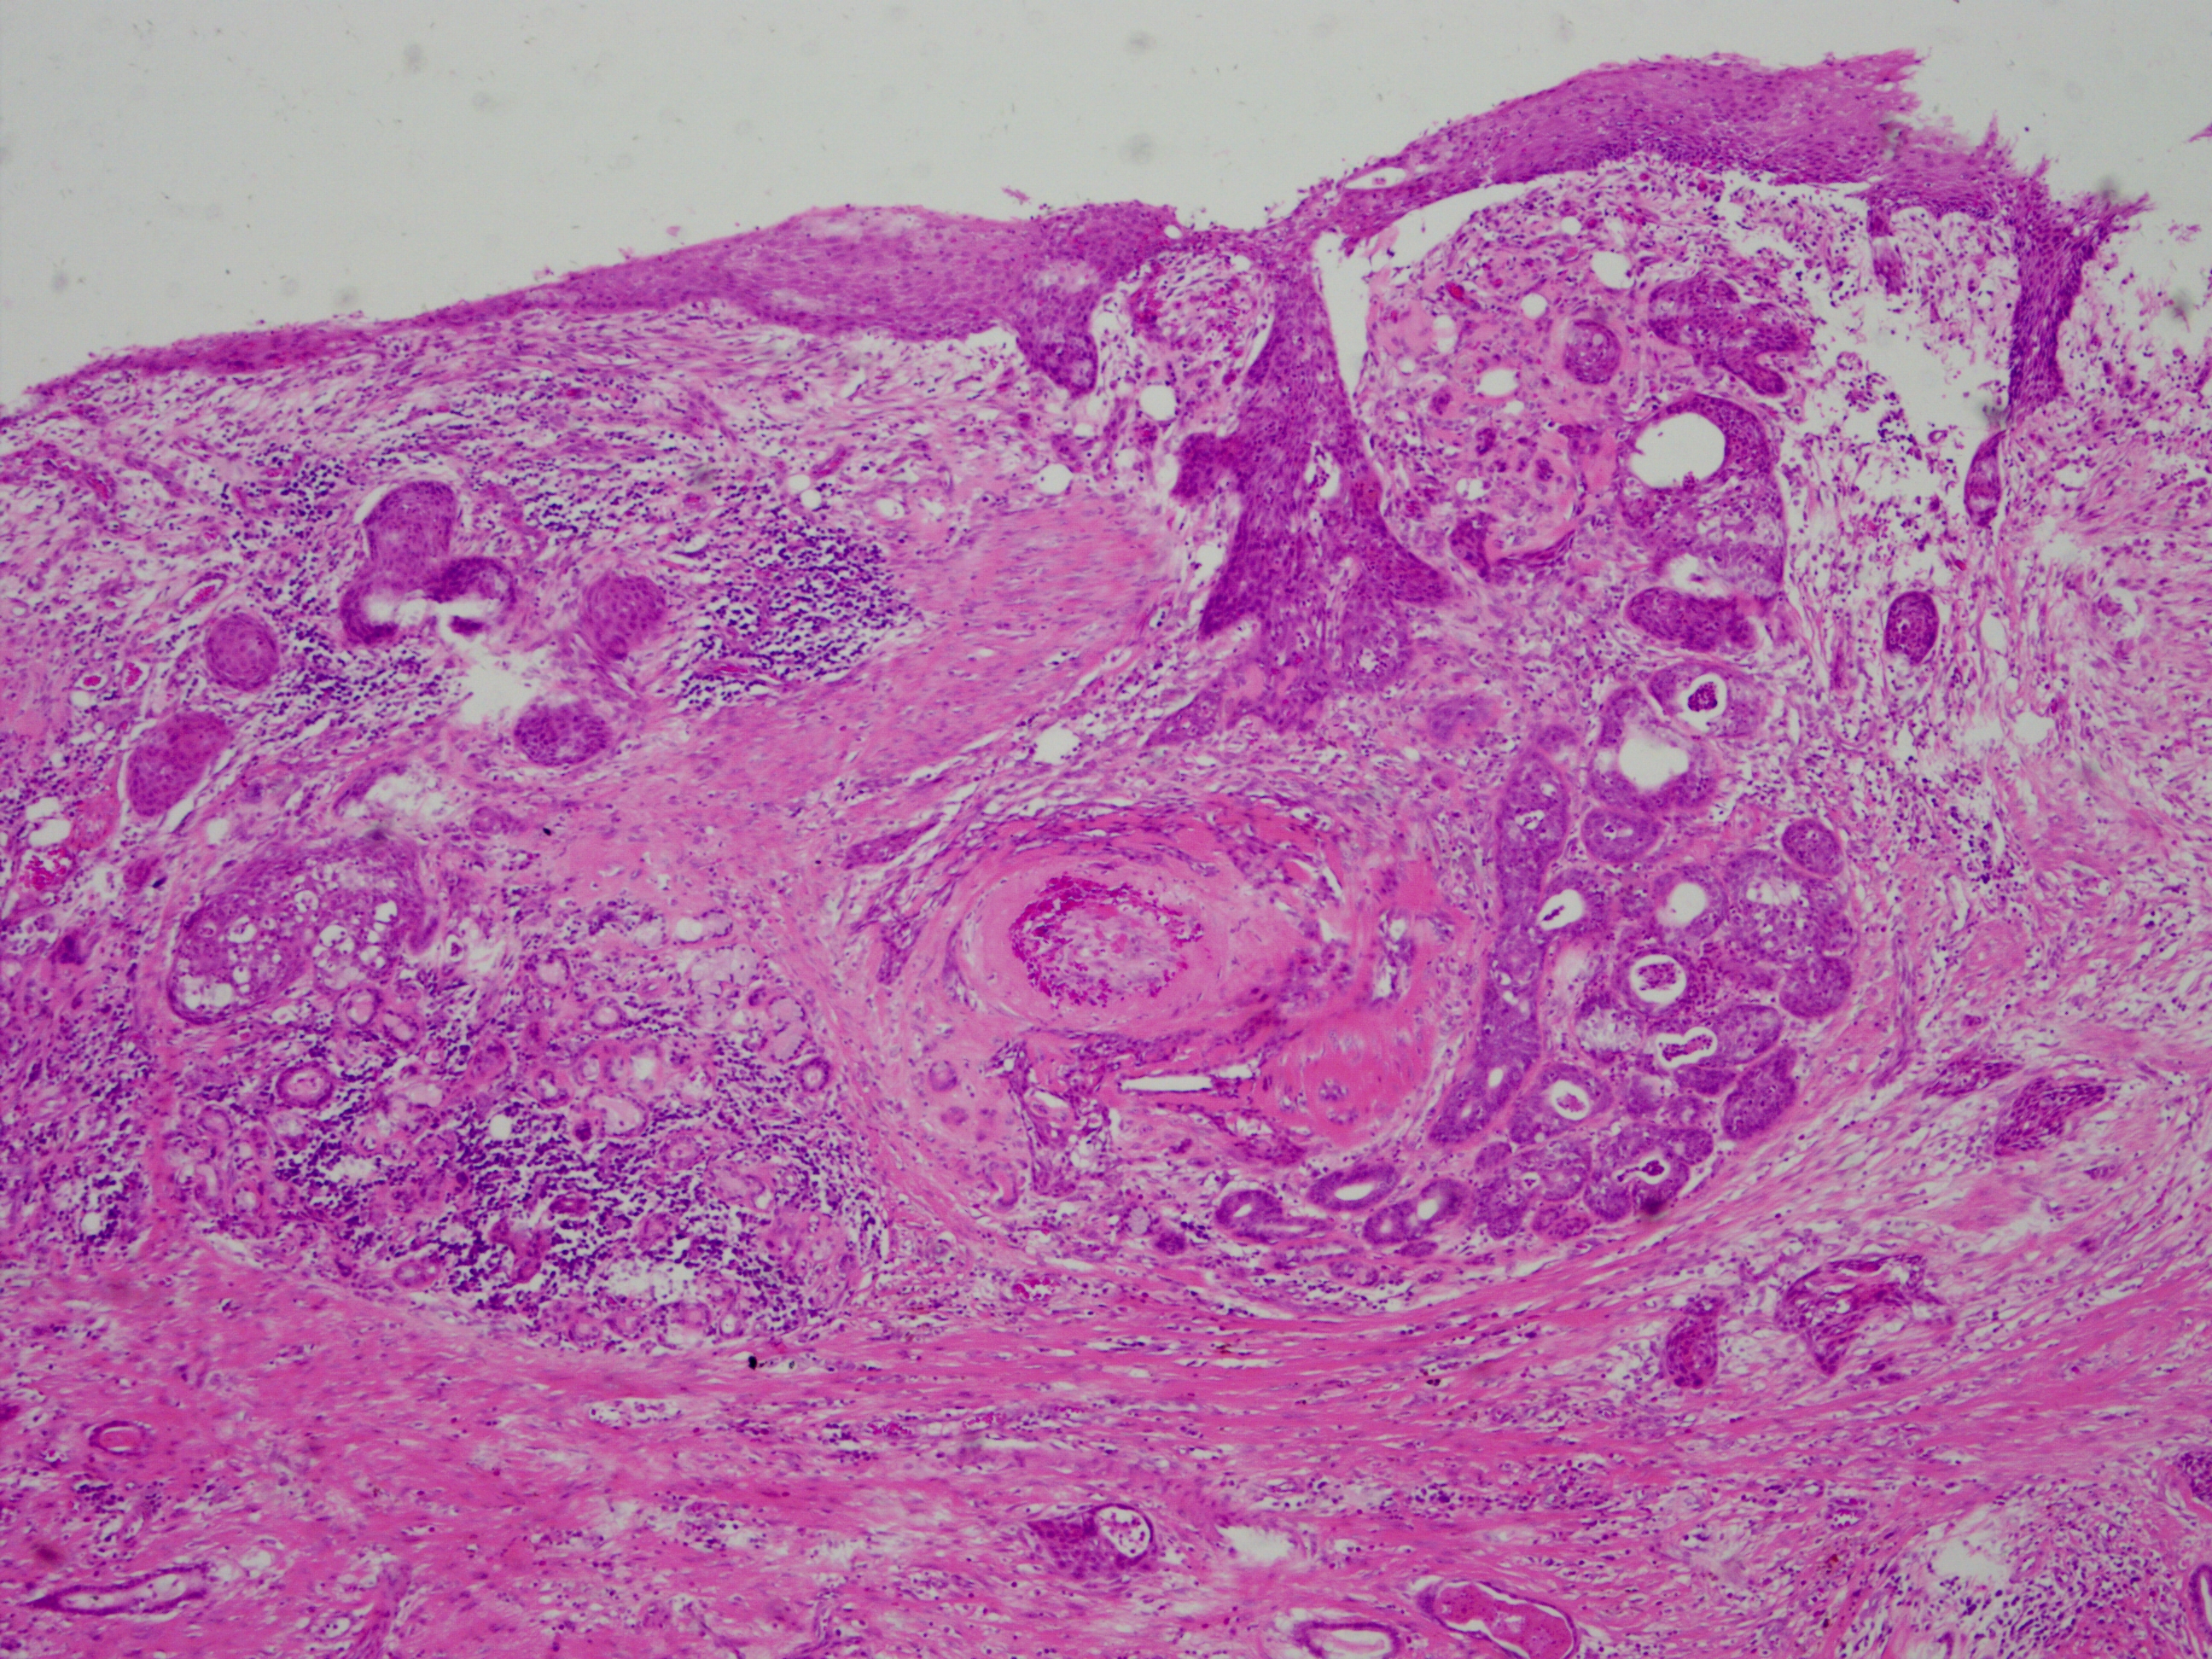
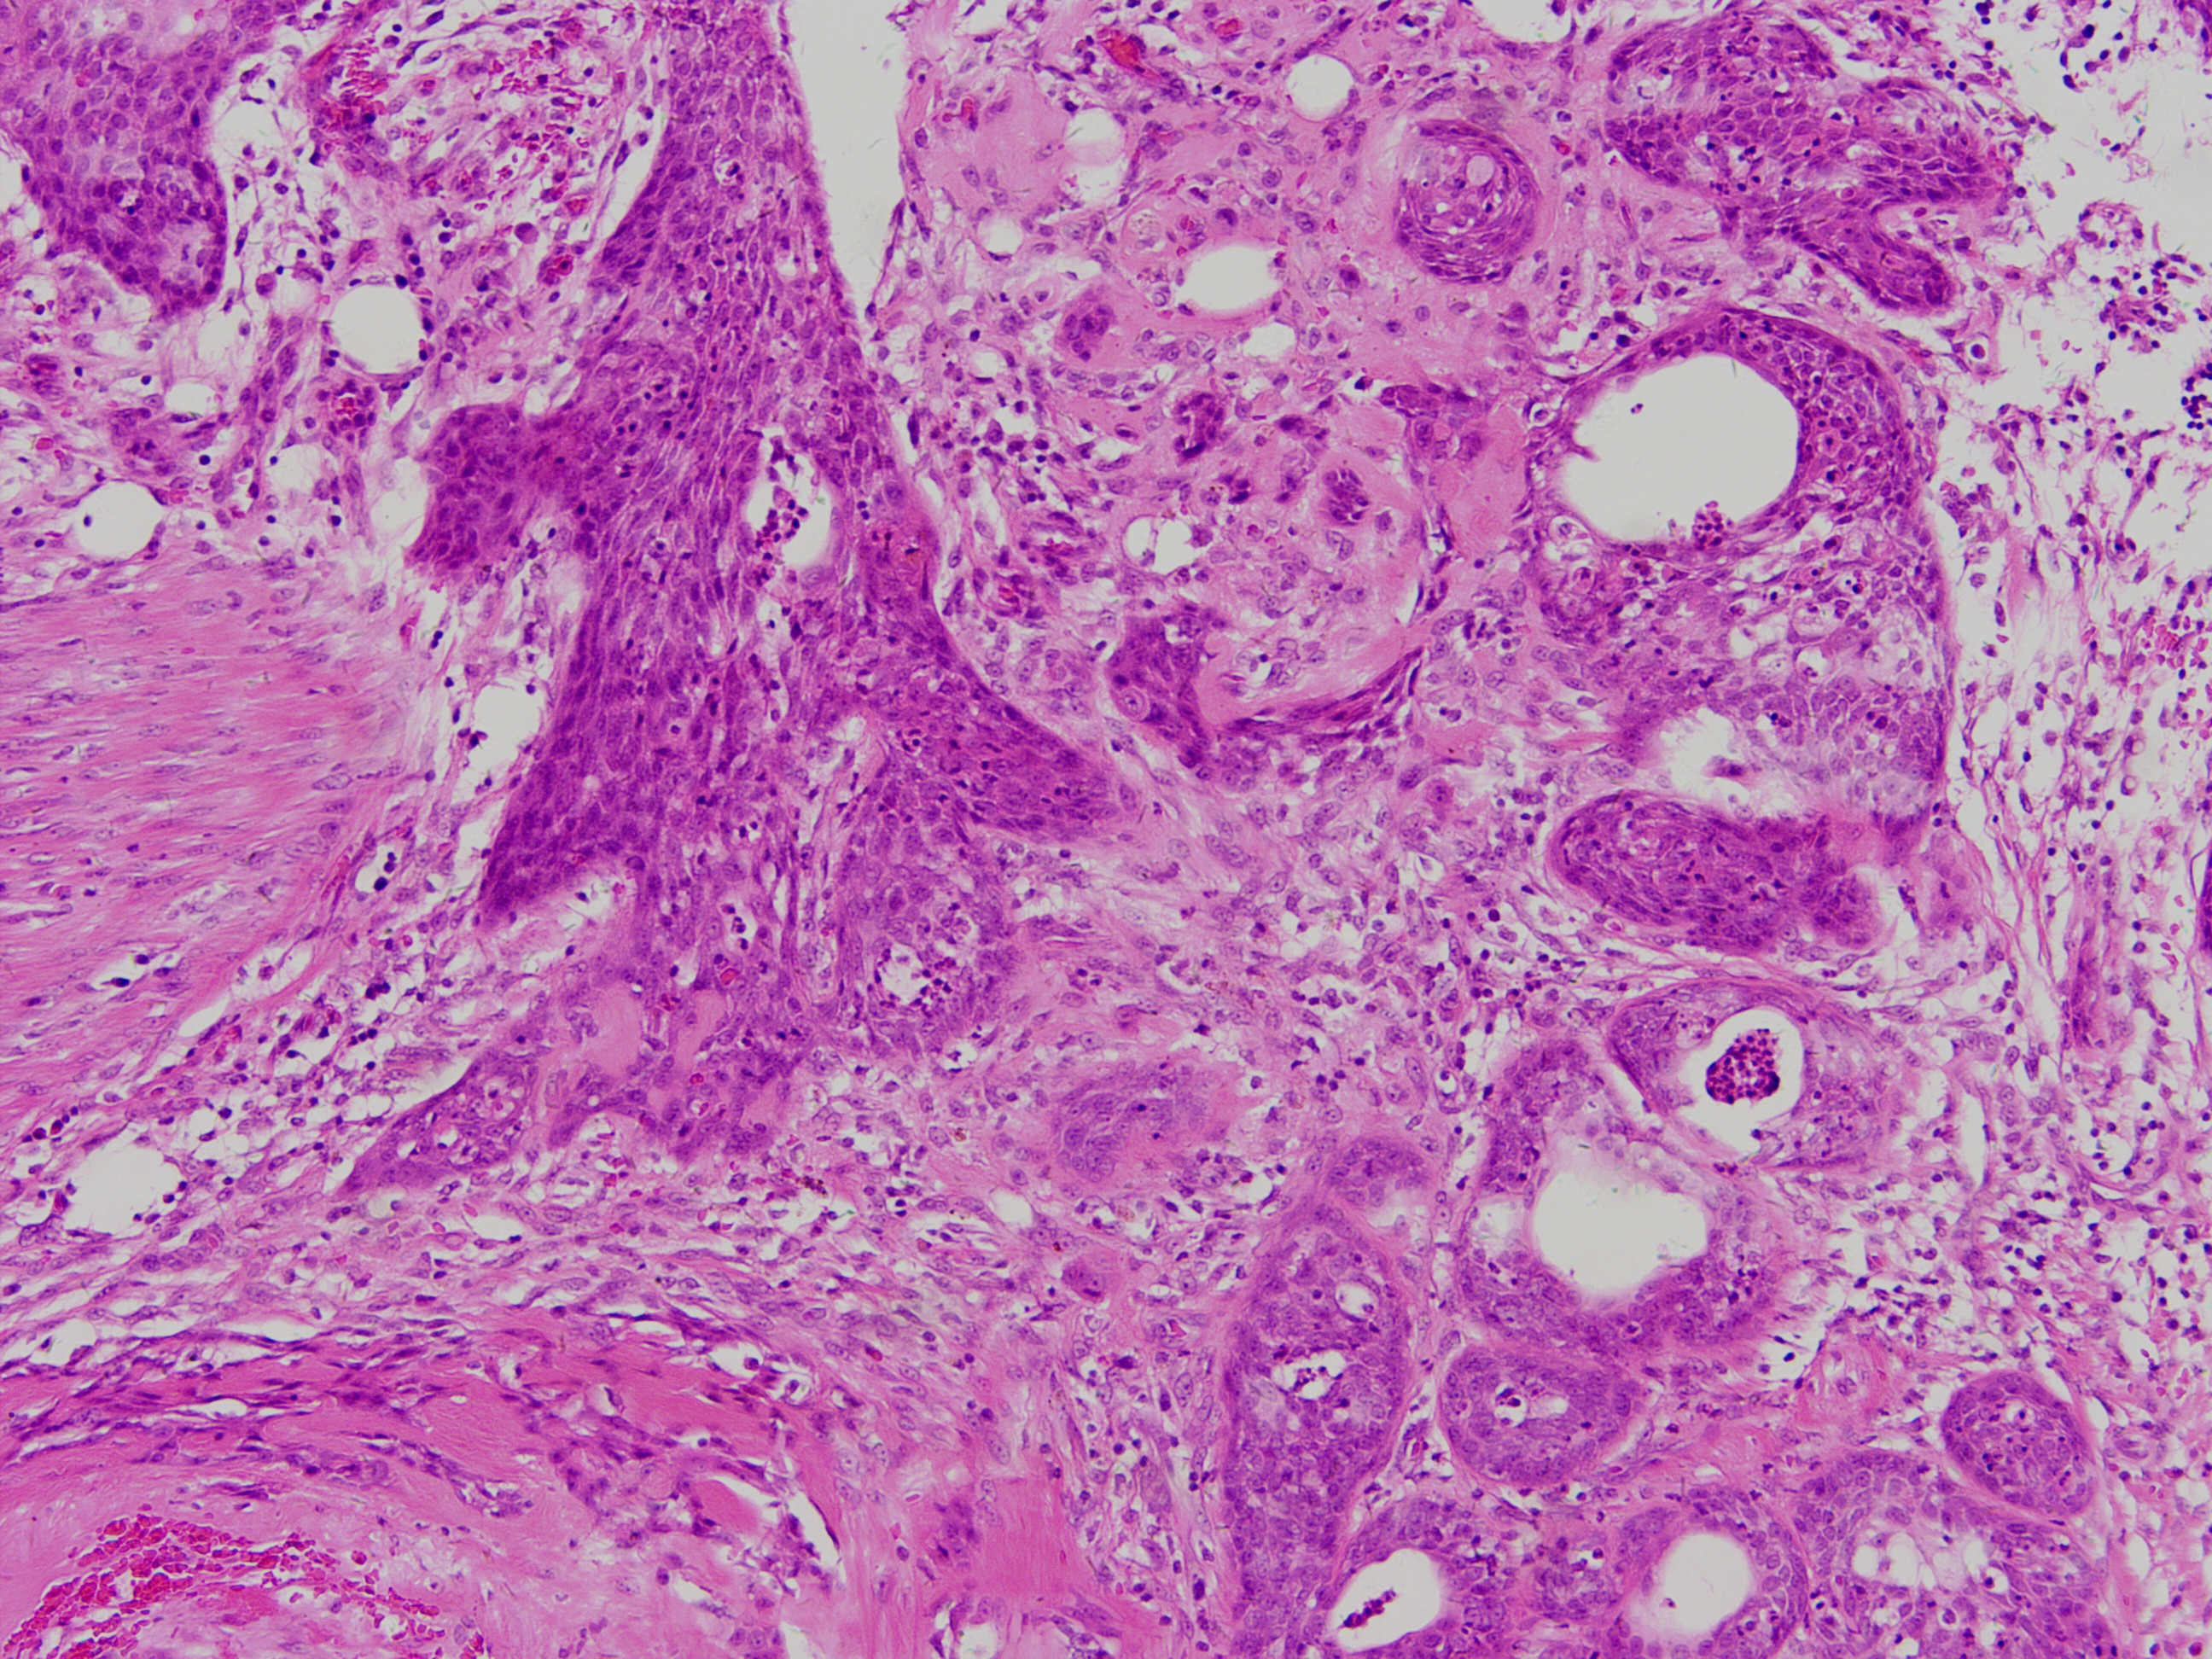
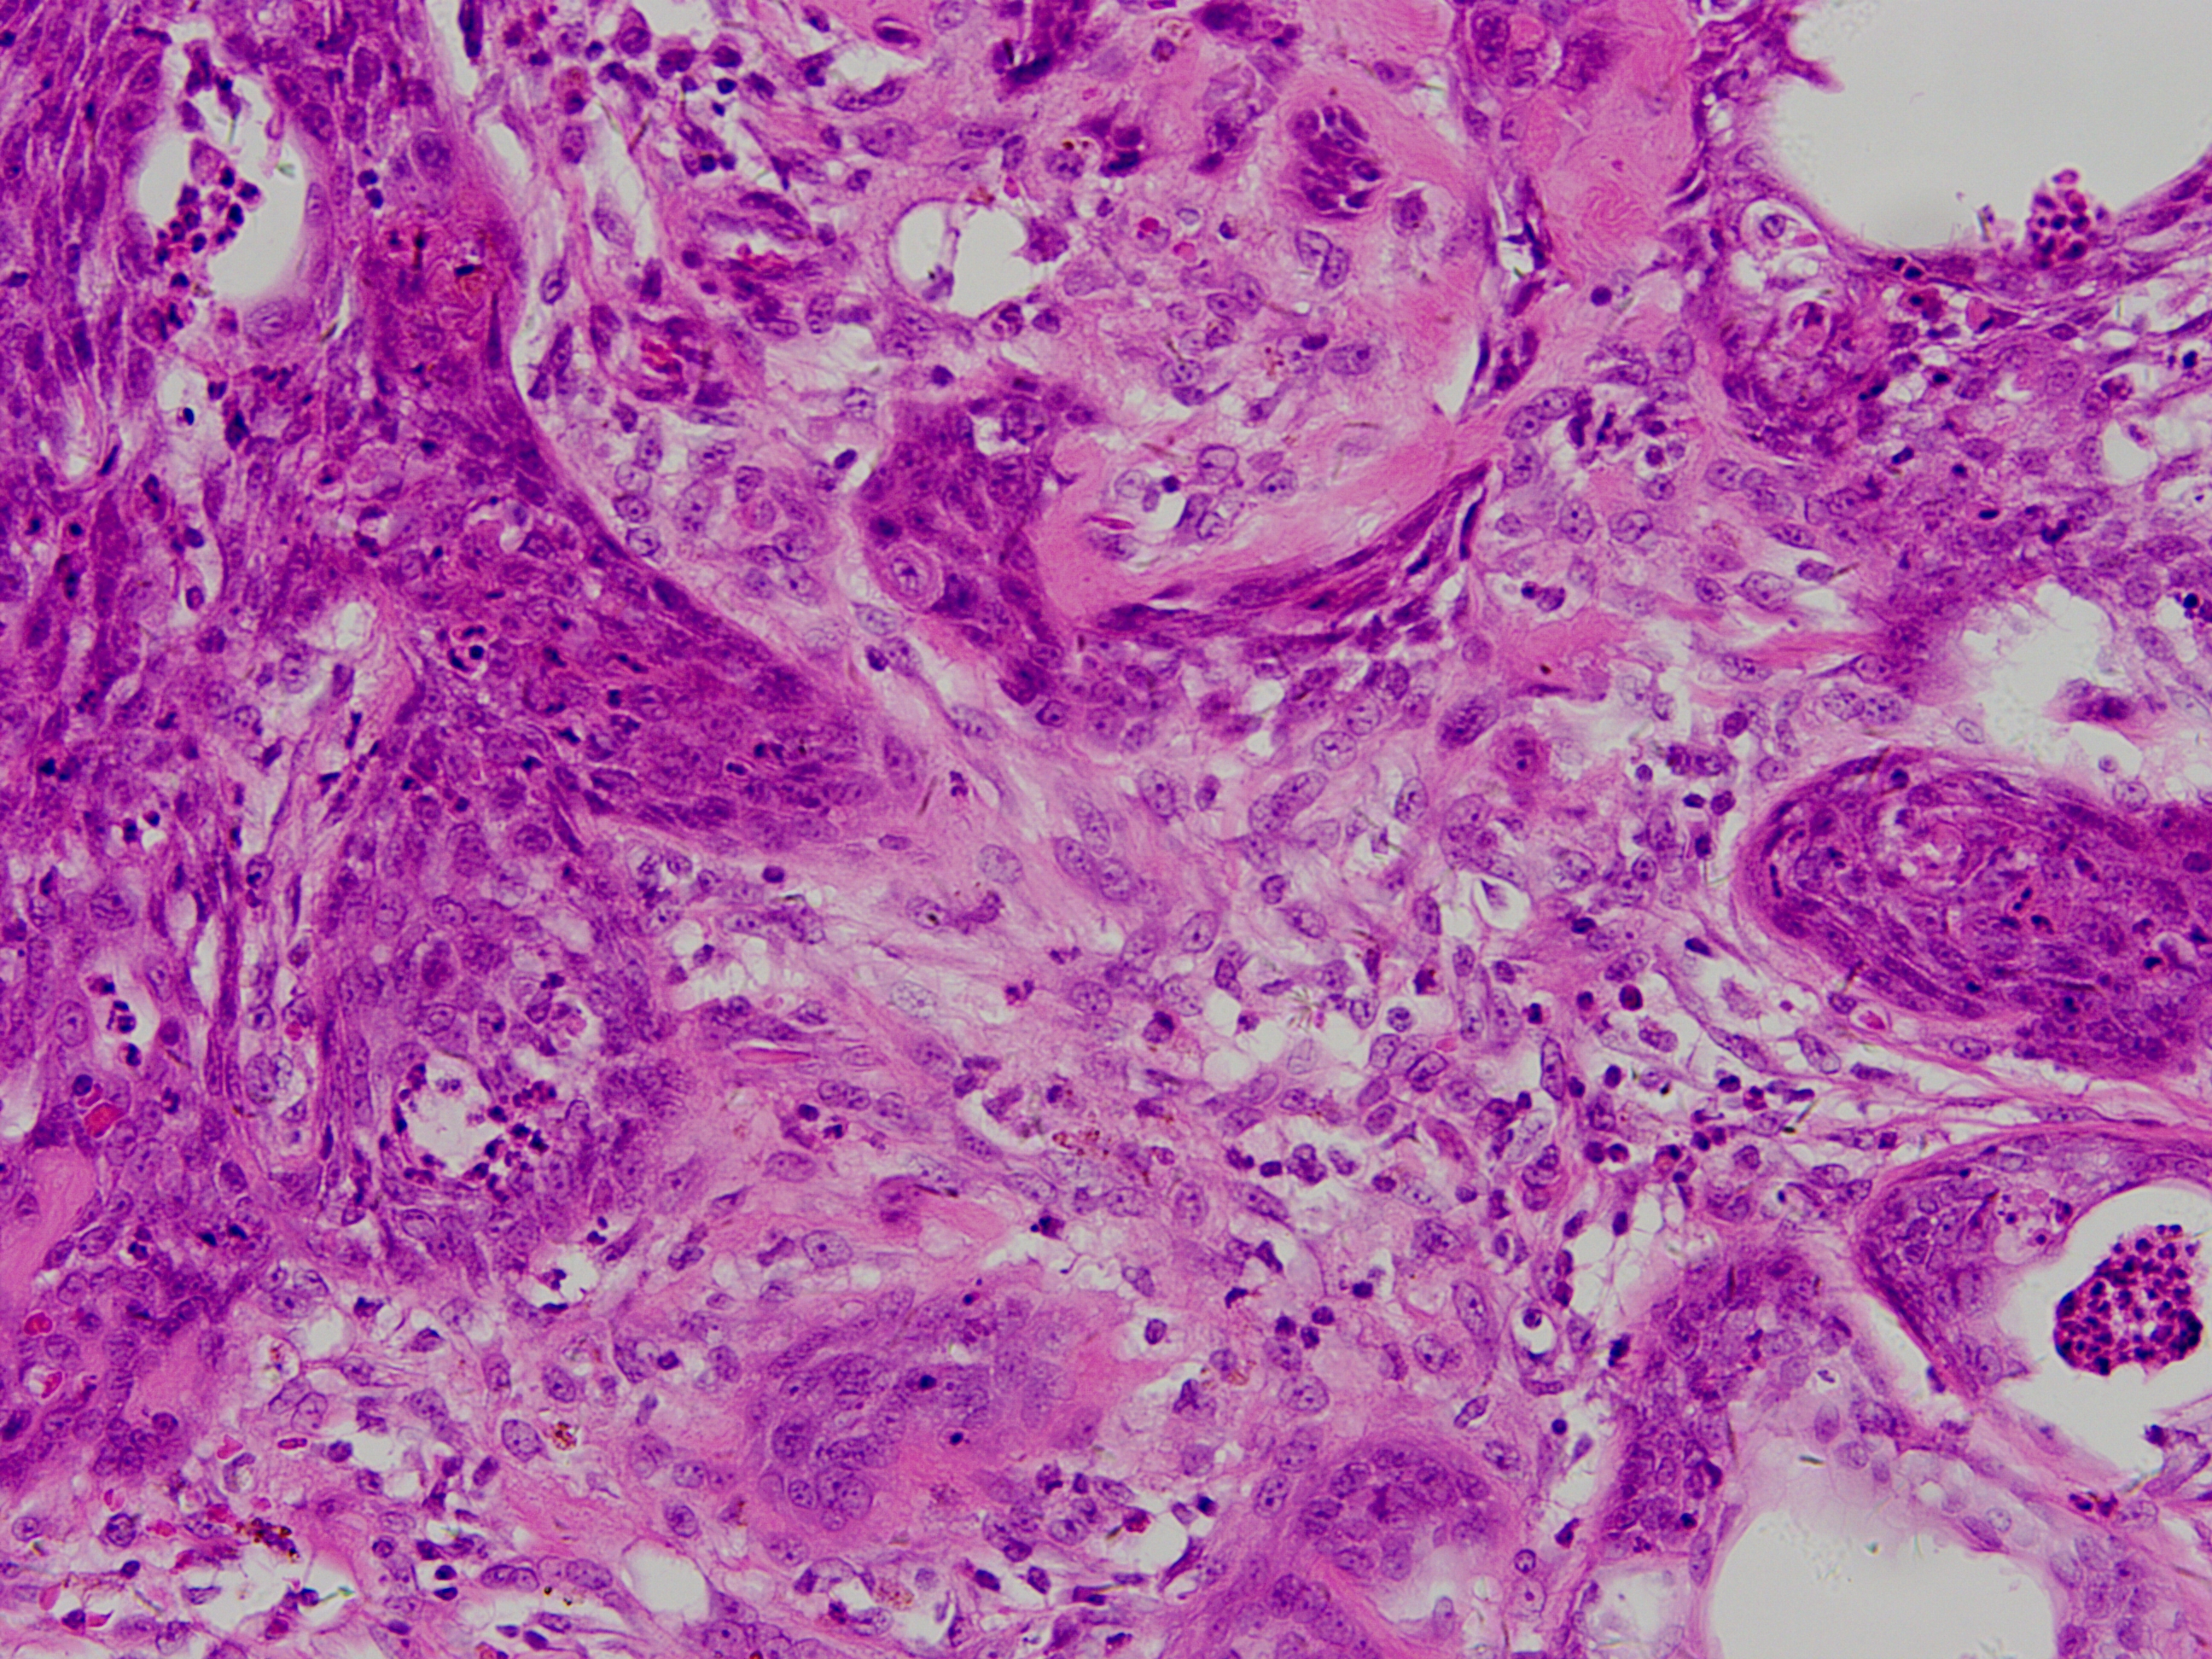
Hematoxylin and eosin section from the oropharynx or palate, with the tumor photographed through the microscope at ×40, ×100 and ×200, in that order.
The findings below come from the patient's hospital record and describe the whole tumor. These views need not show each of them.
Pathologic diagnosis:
Moderately differentiated squamous cell carcinoma of the oropharynx or palate.
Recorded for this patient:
The record shows no perineural invasion (PNI), intravascular tumor emboli or lymph node metastasis. The record gives the resection margin as negative.